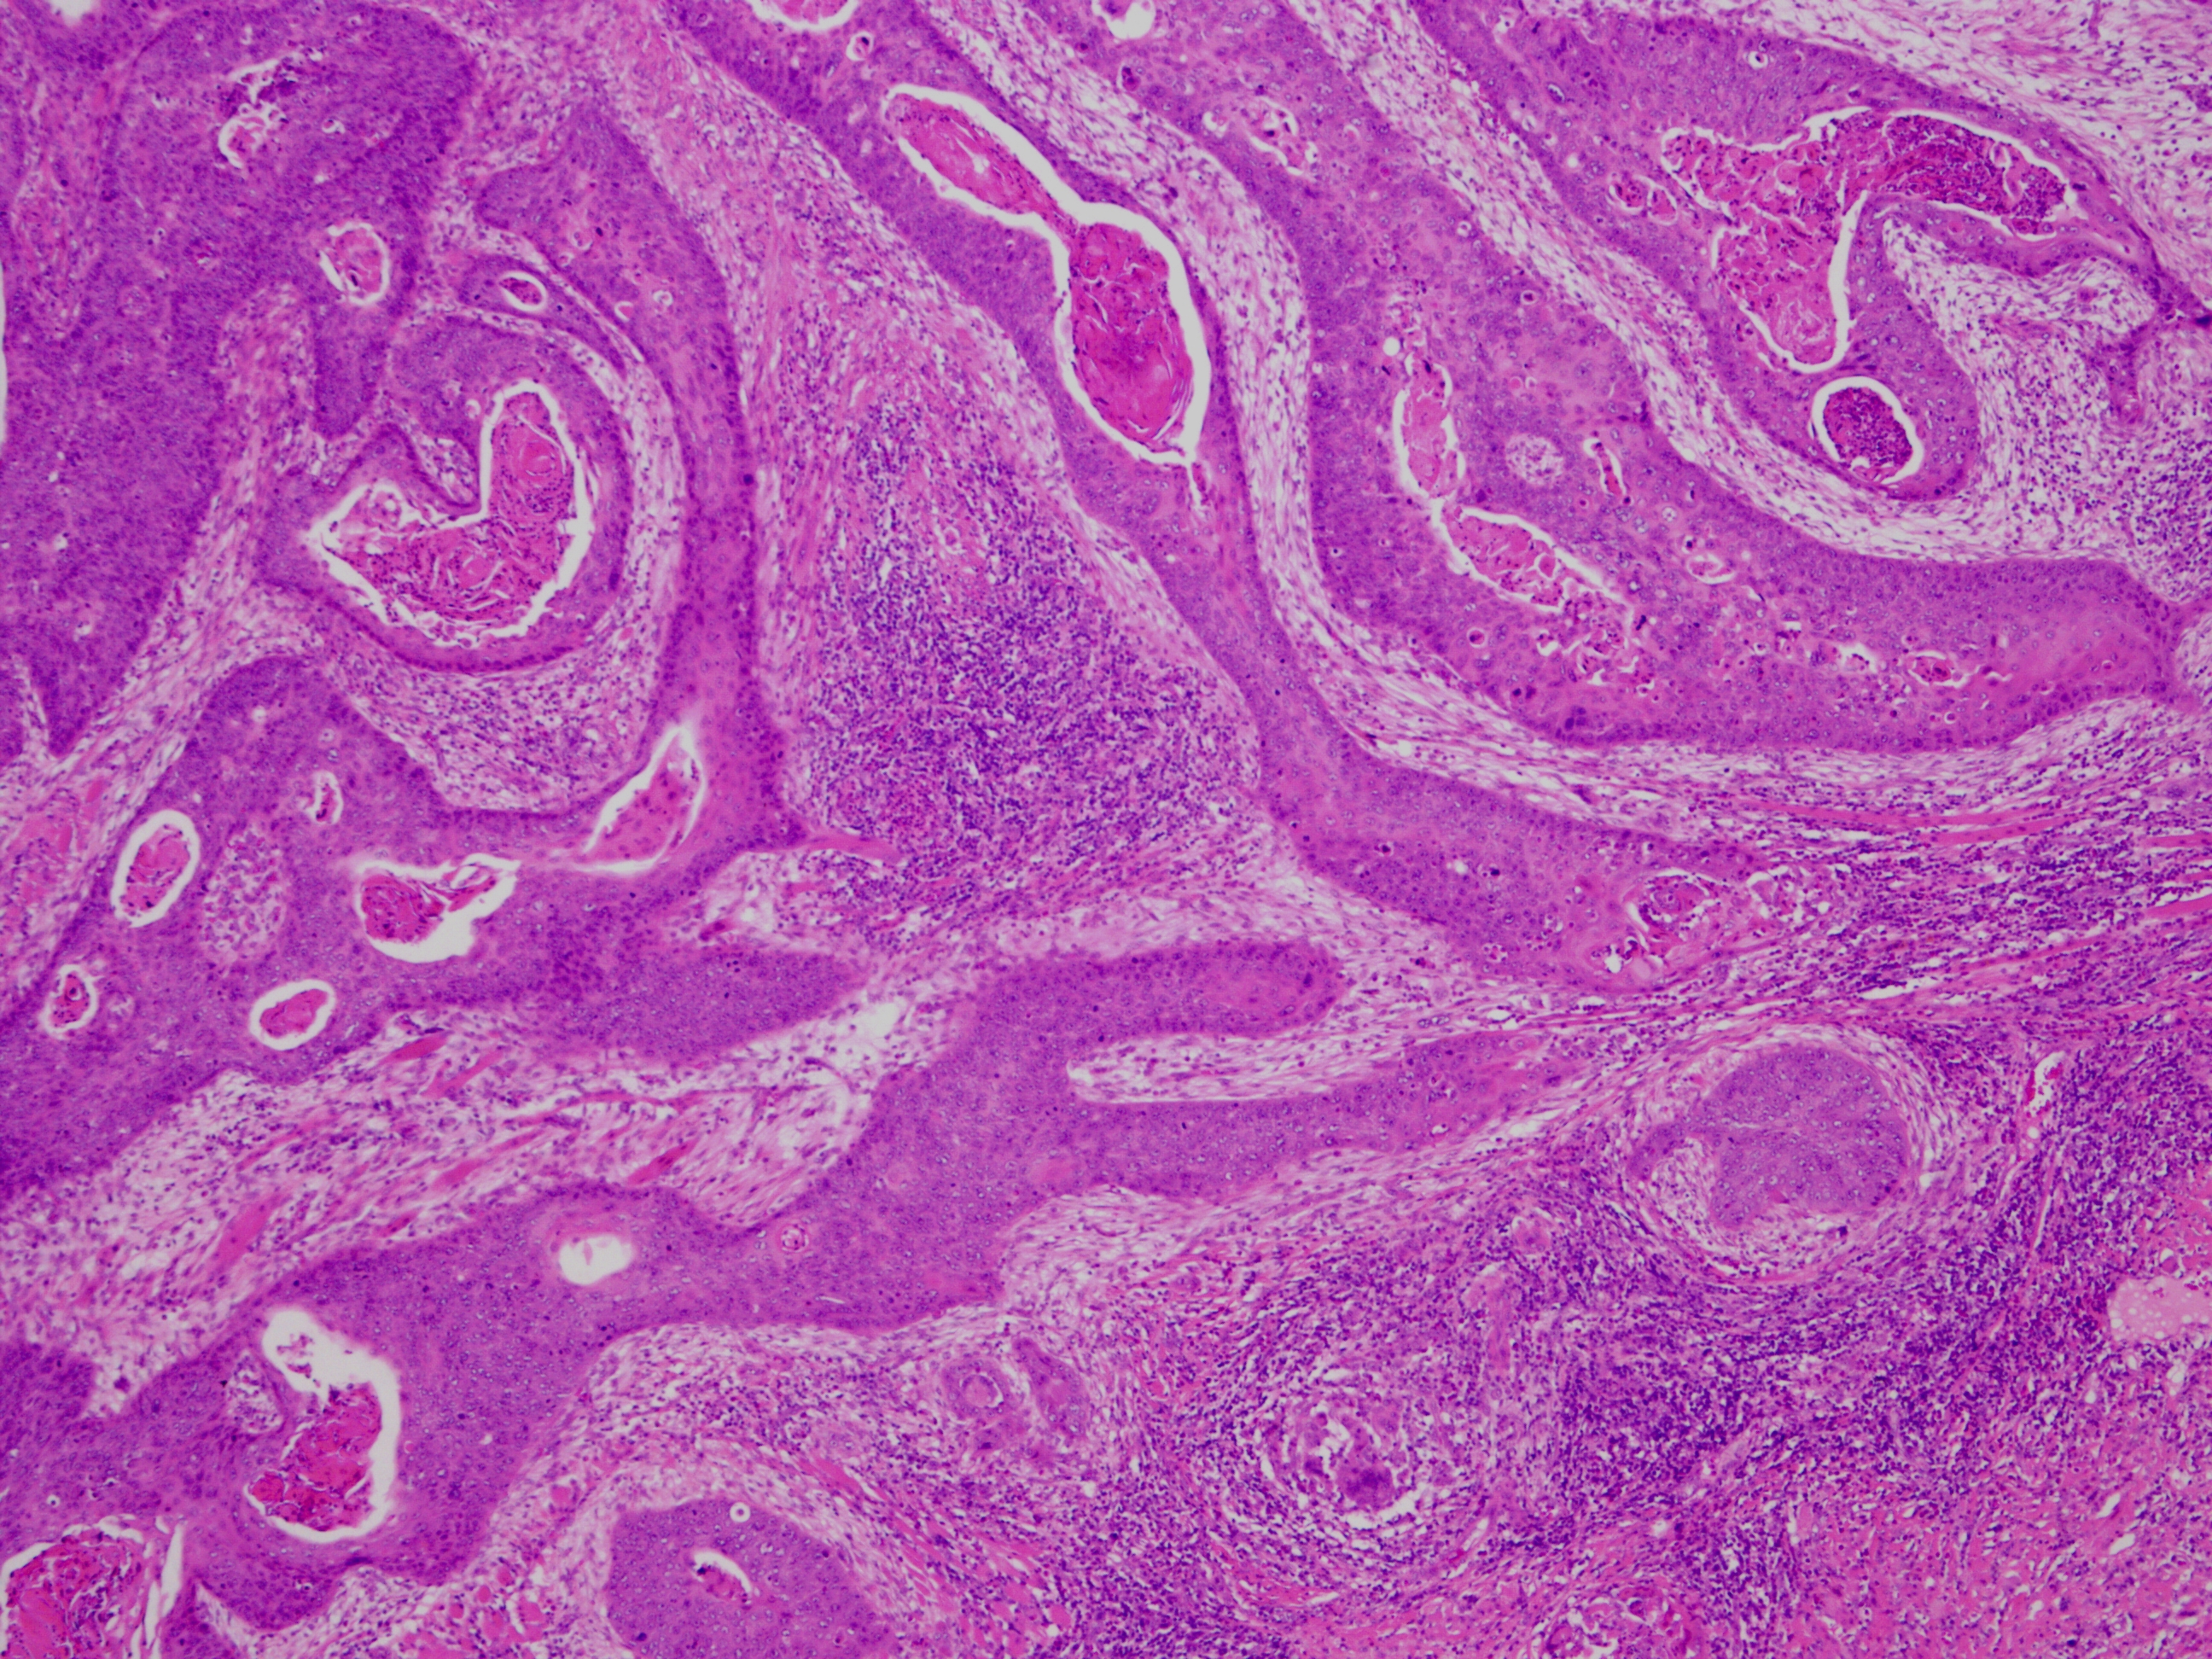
Above: ×40.
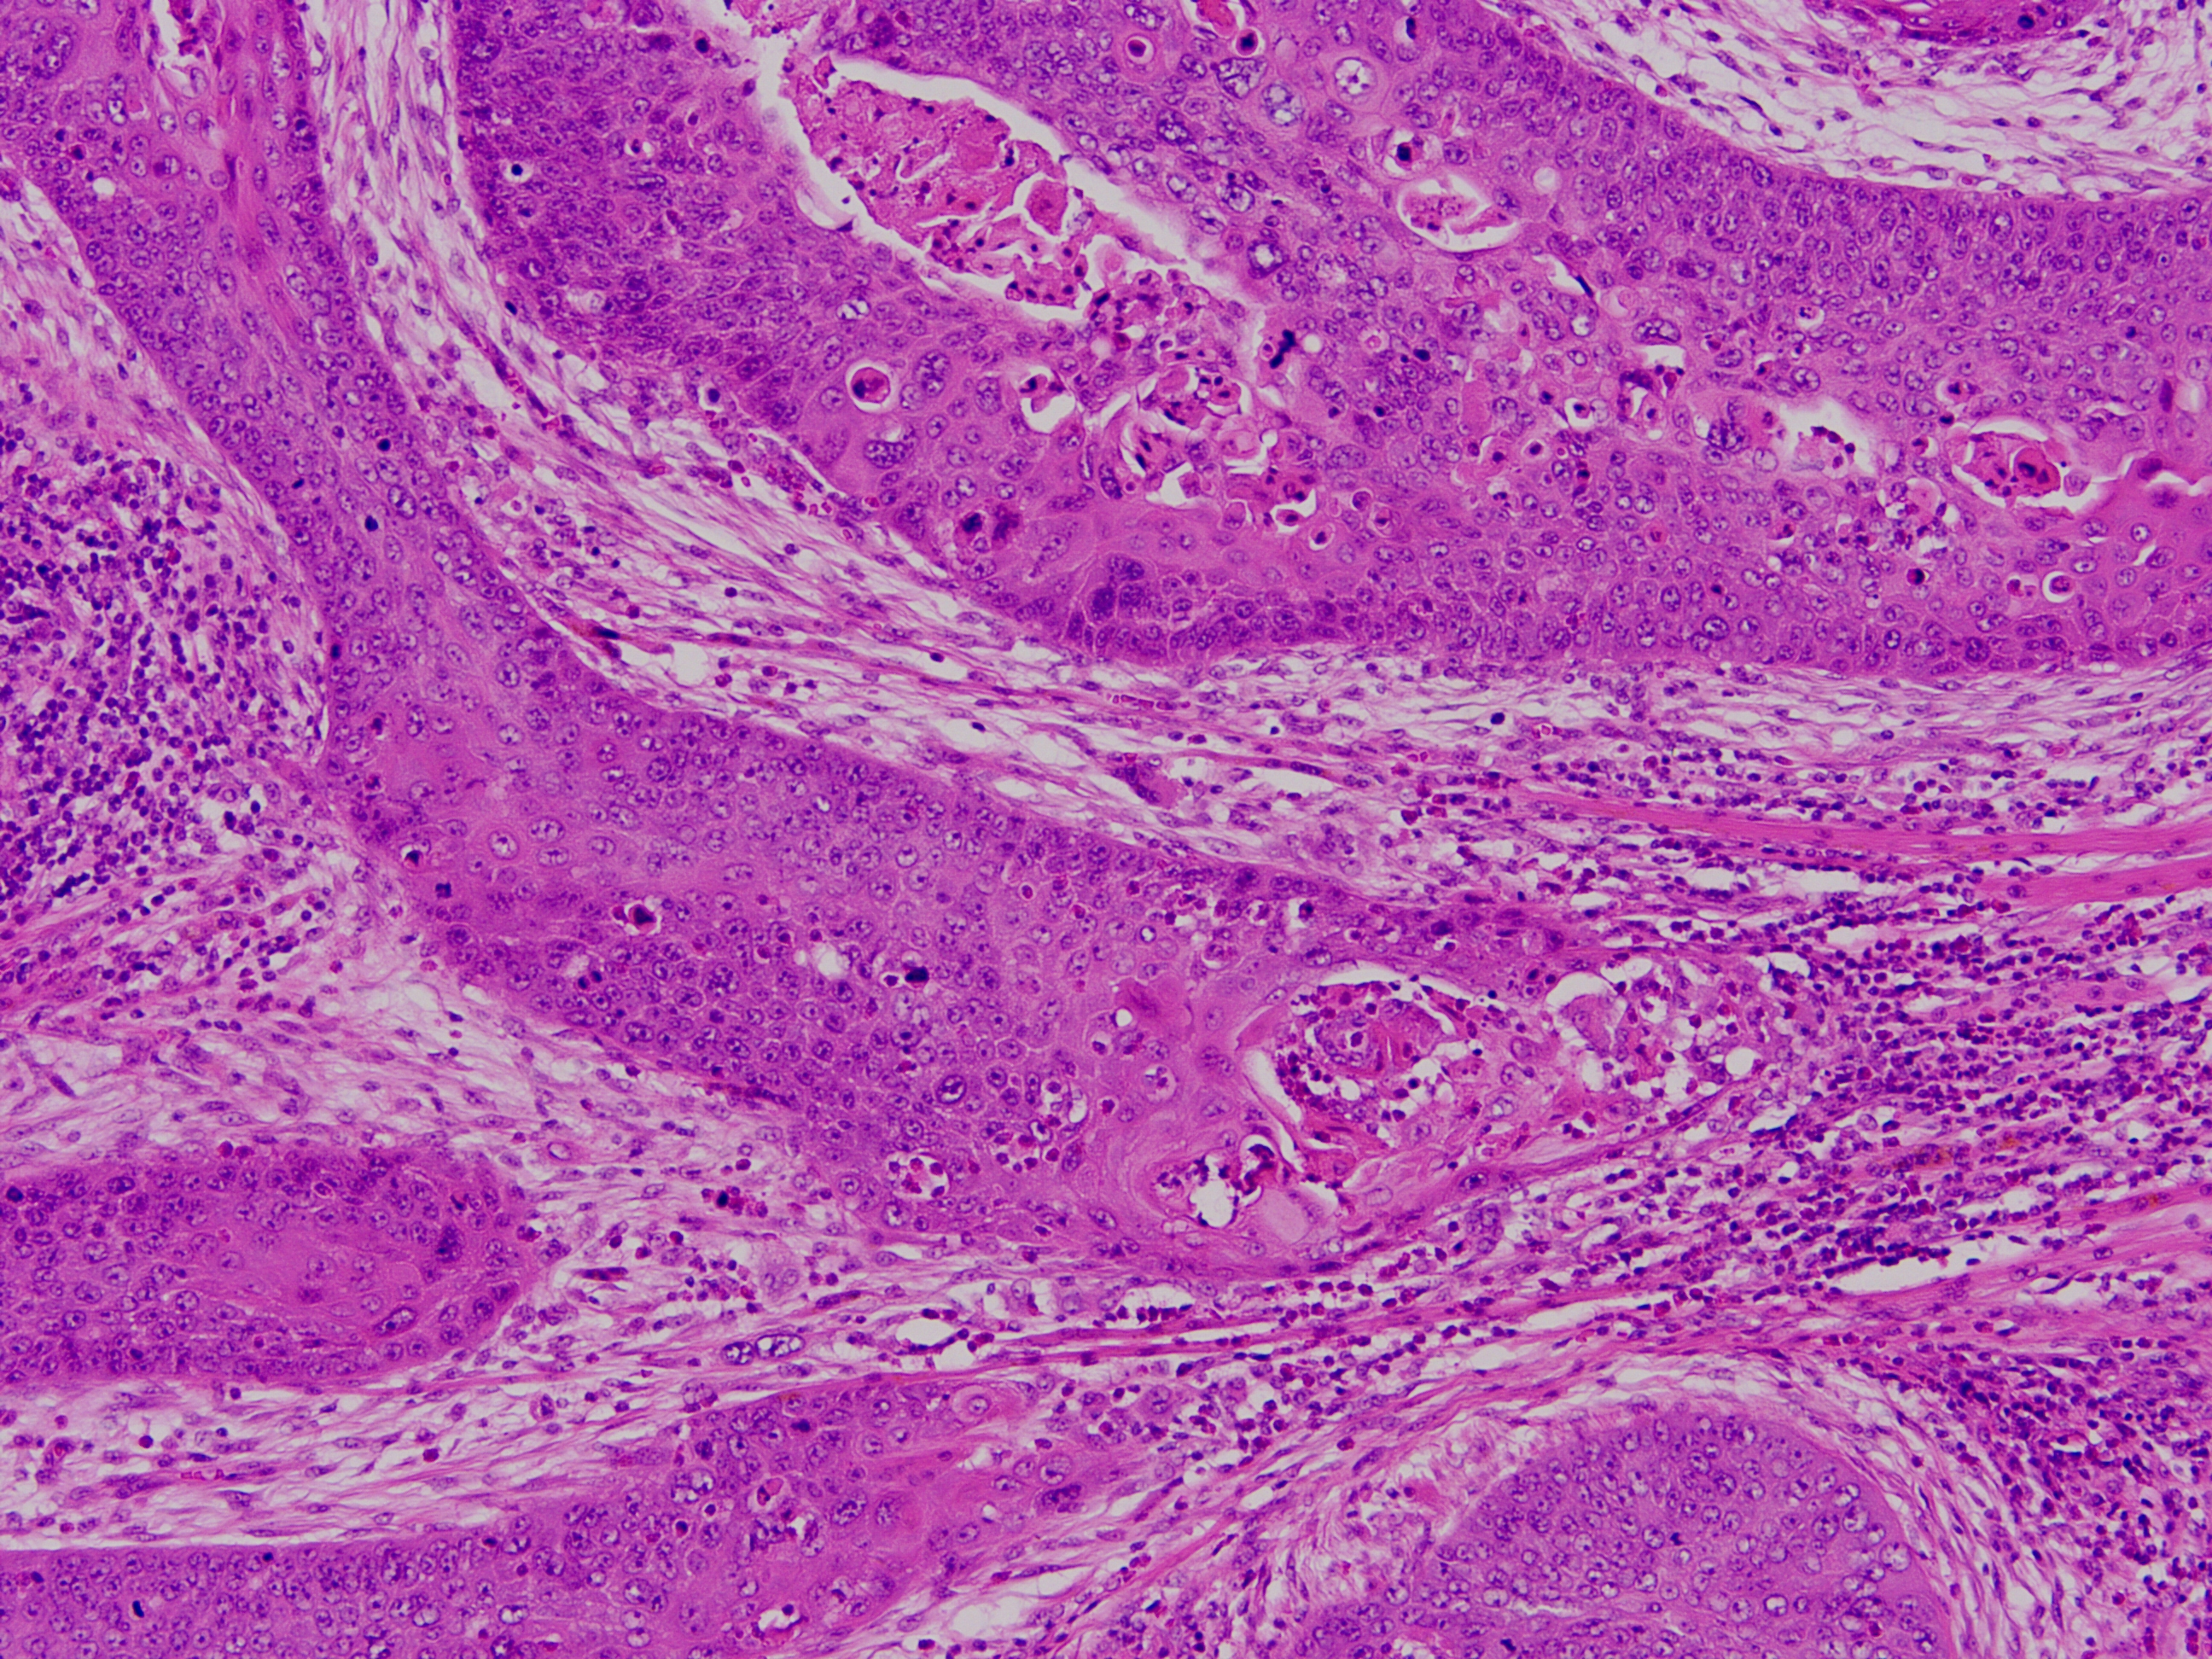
Above: ×100.
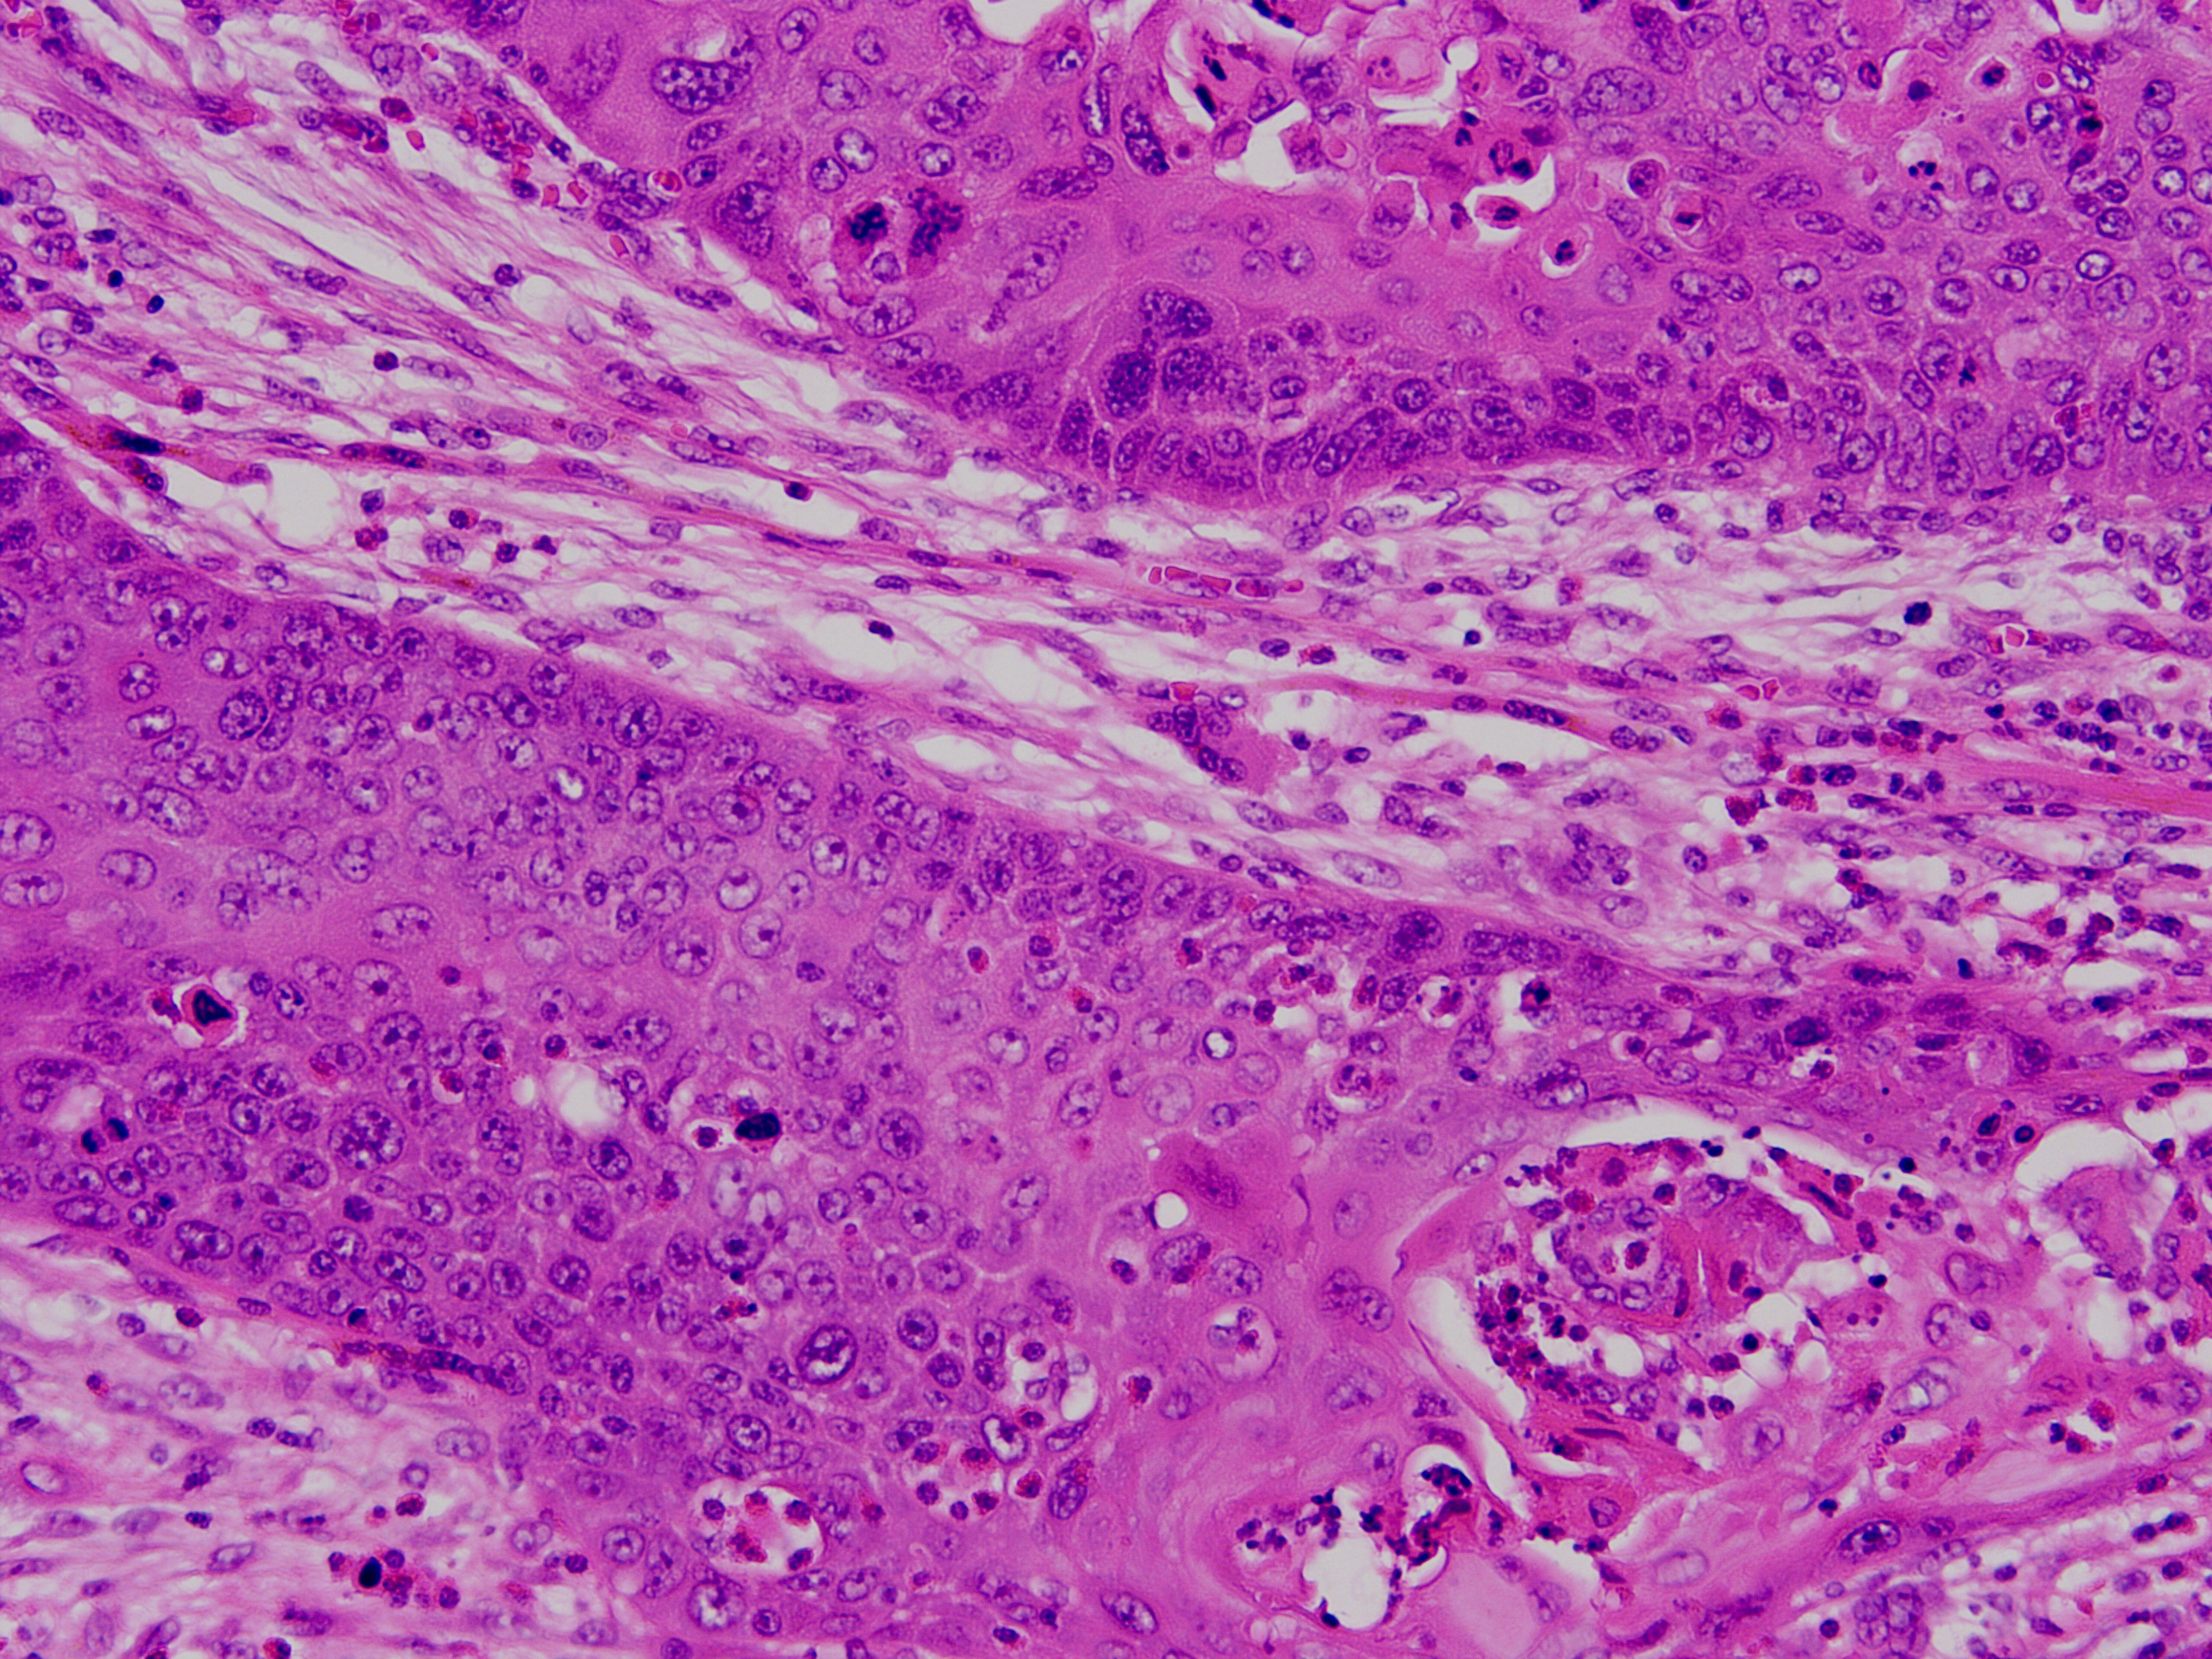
Above: ×200.
Light microscopy, hematoxylin and eosin stain, tissue from the tongue. In view is the center of the lesion.
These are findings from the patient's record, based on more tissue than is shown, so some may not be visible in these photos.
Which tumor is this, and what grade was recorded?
Moderately differentiated squamous cell carcinoma (G2).
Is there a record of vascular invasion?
No.
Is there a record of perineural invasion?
No.
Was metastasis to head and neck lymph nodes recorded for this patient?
No.
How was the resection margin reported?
Negative.